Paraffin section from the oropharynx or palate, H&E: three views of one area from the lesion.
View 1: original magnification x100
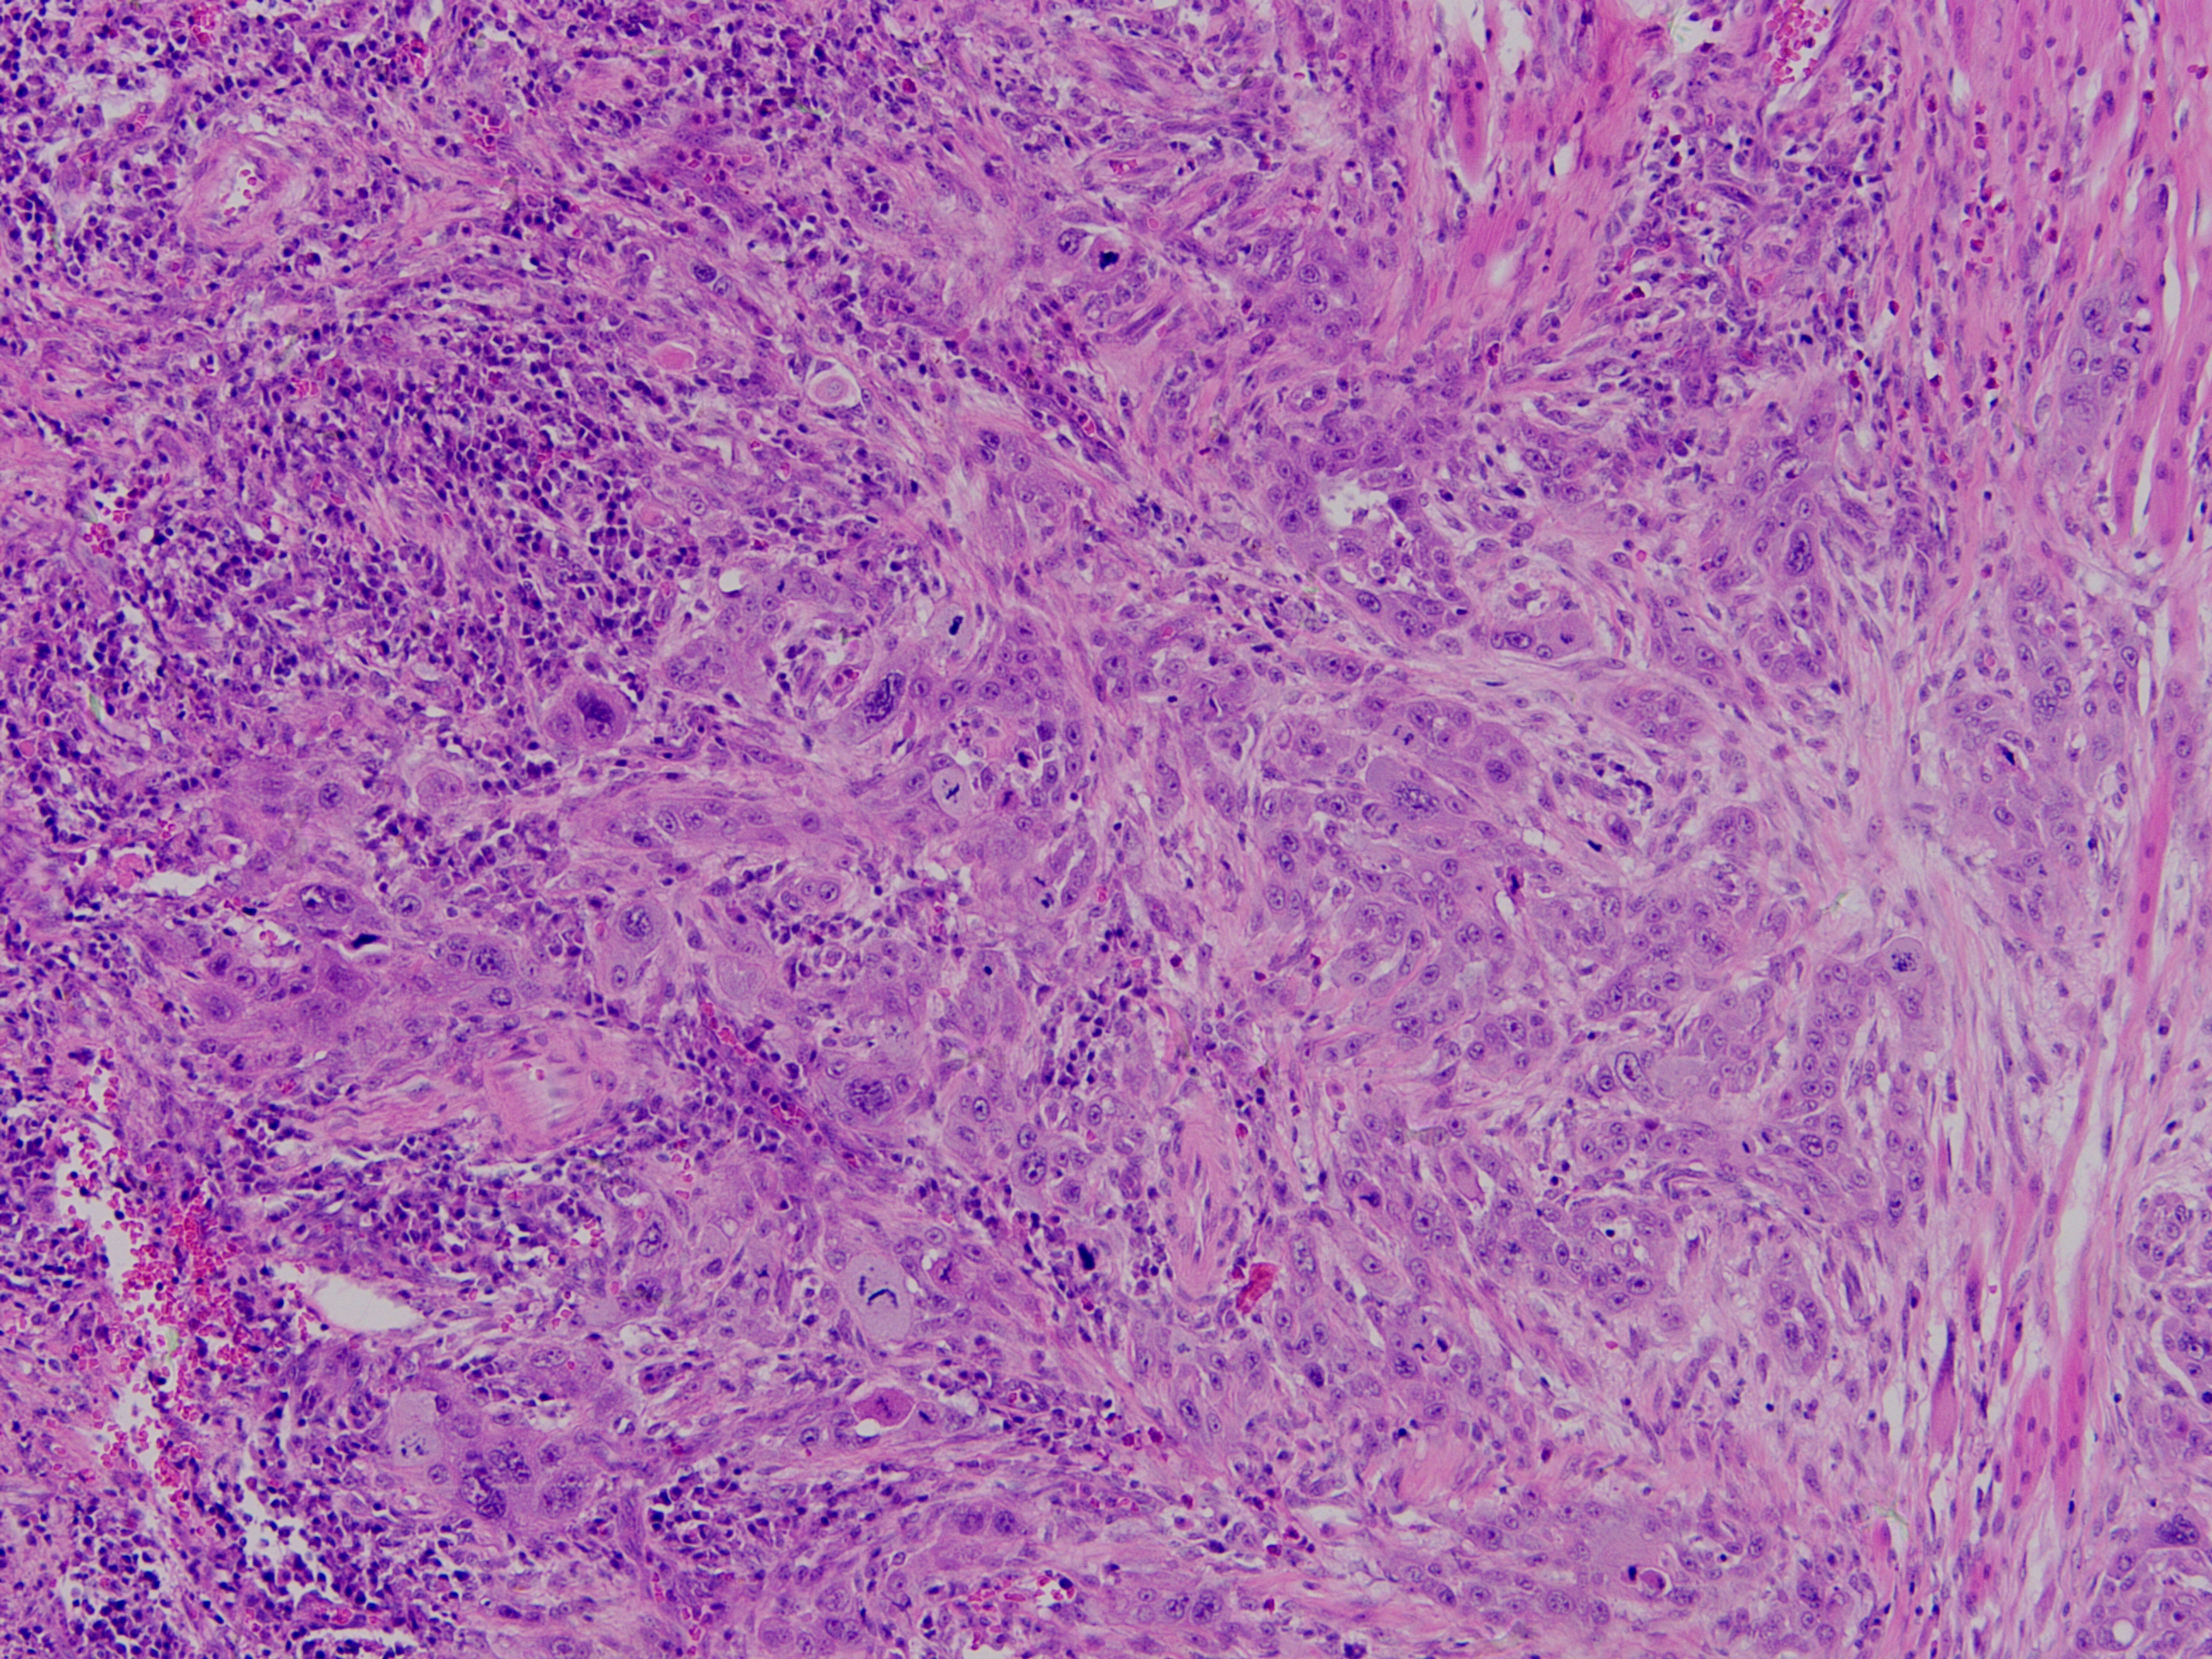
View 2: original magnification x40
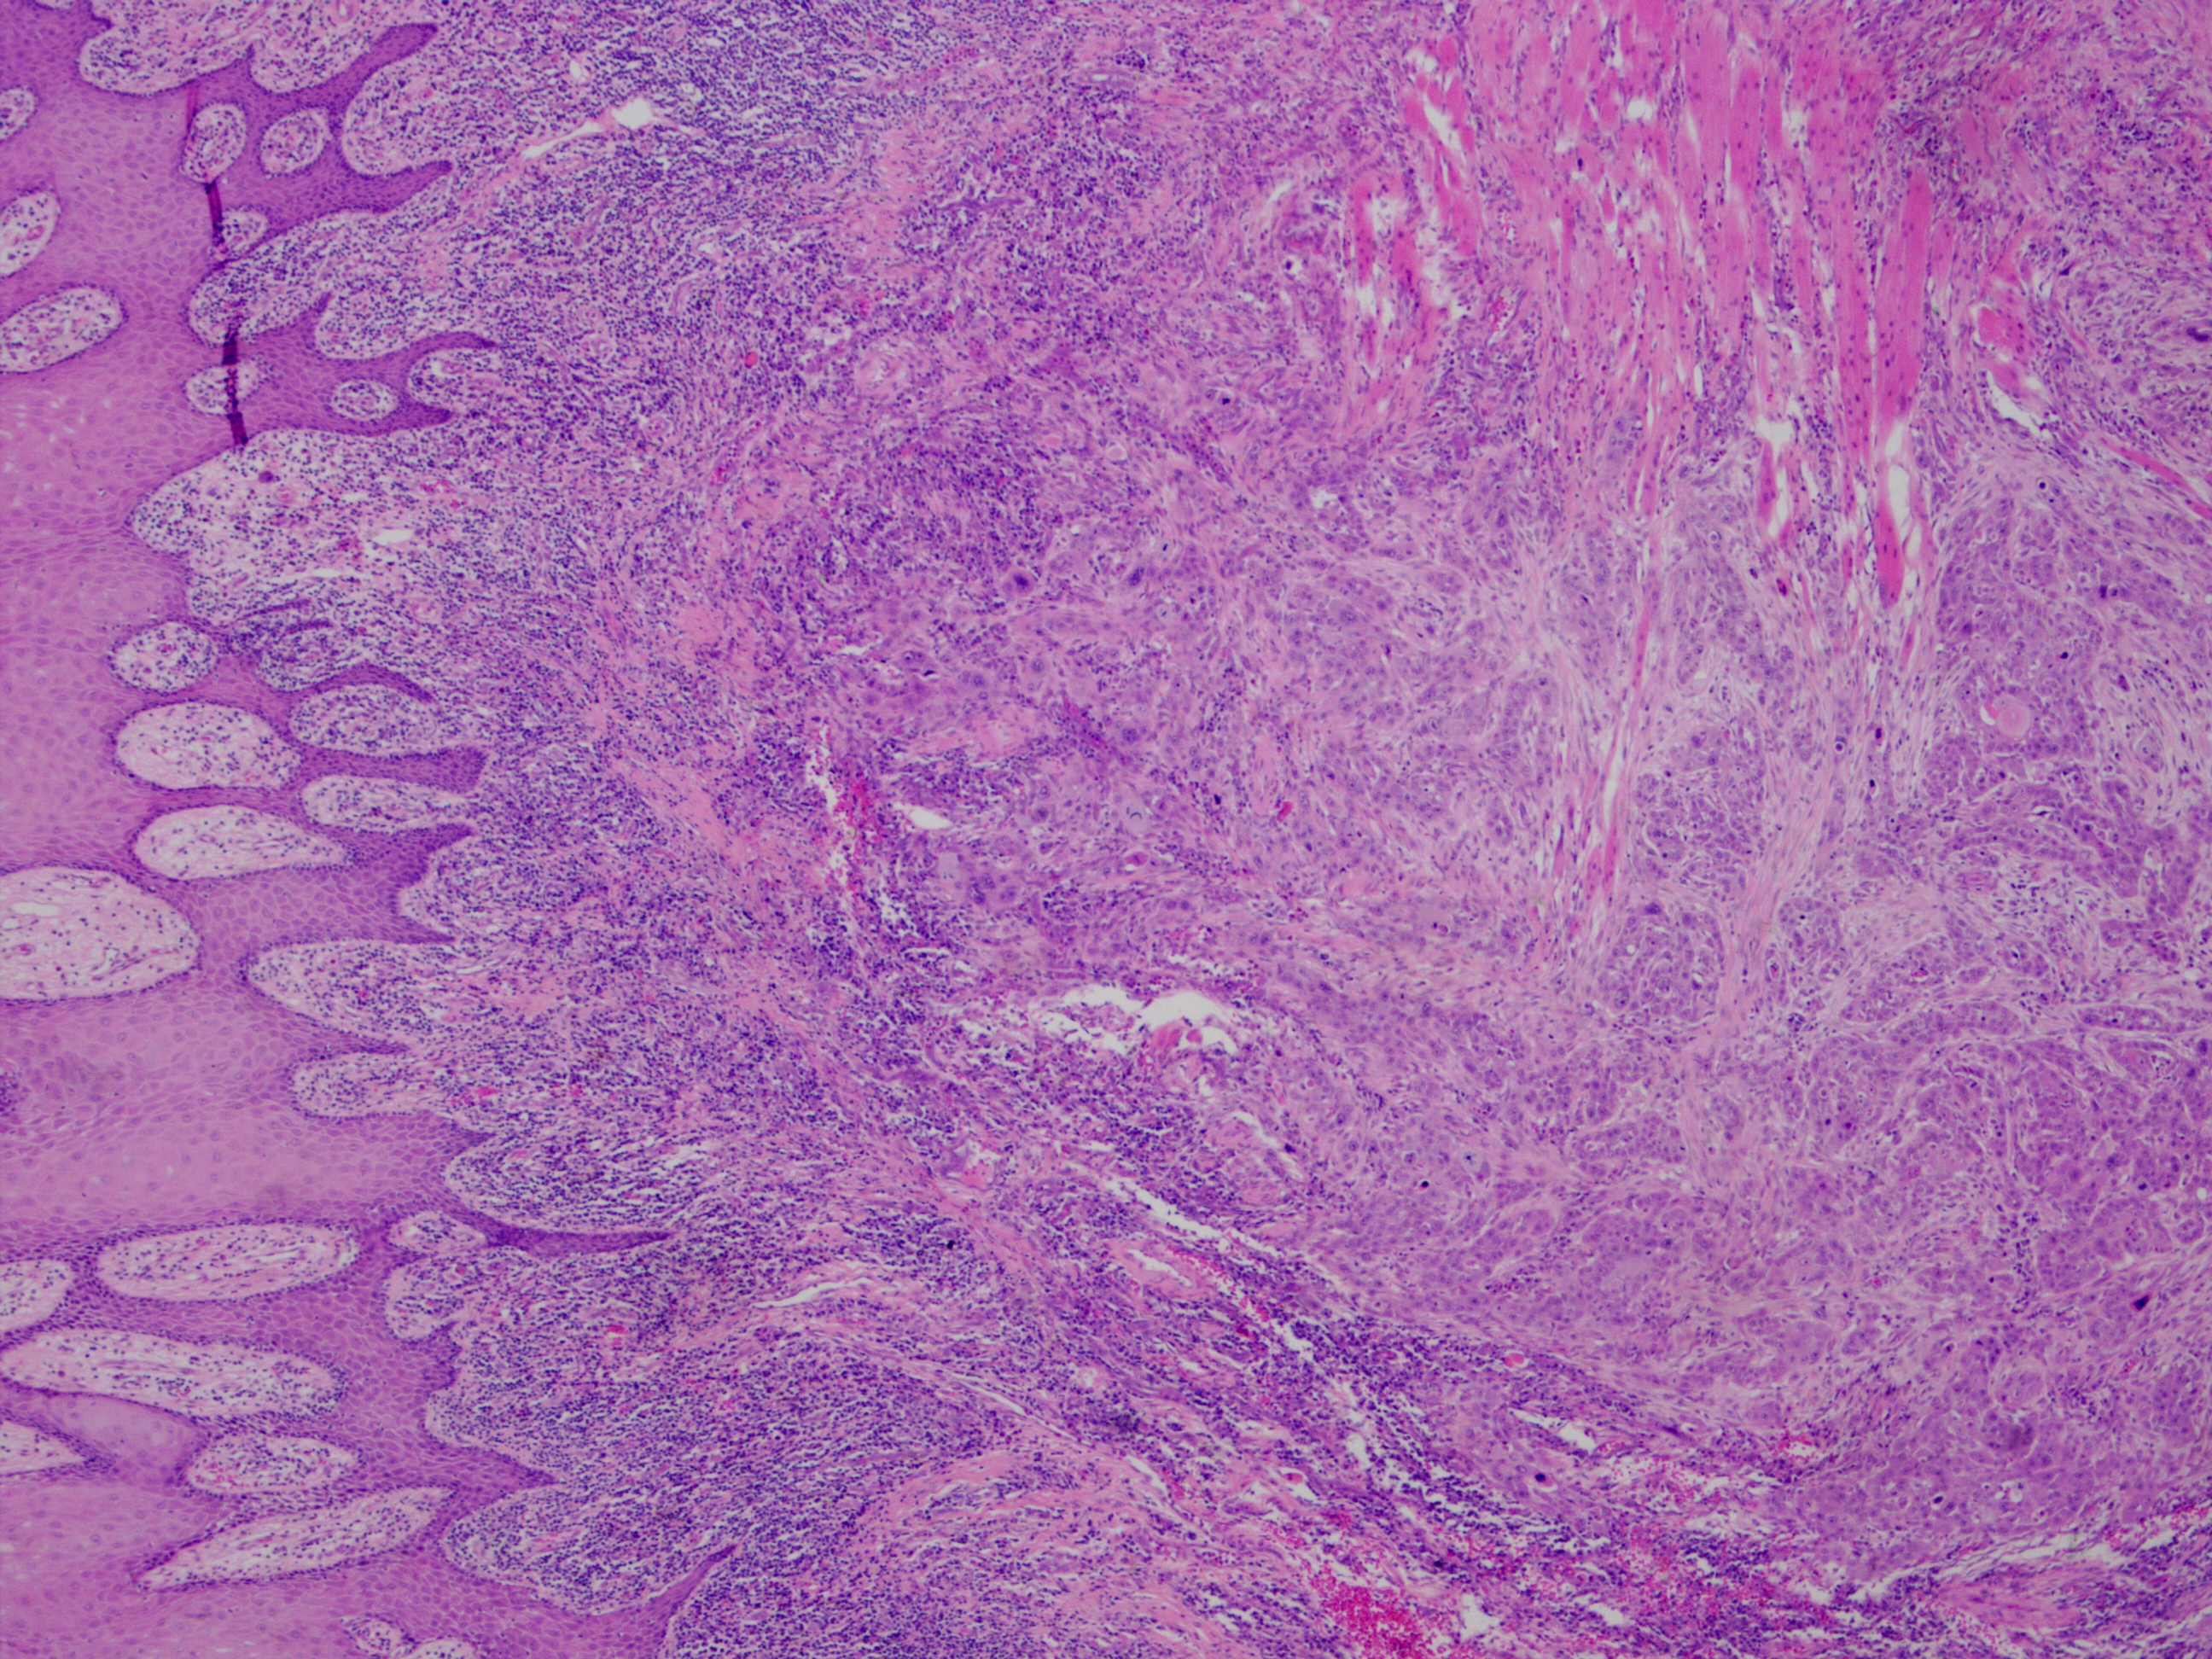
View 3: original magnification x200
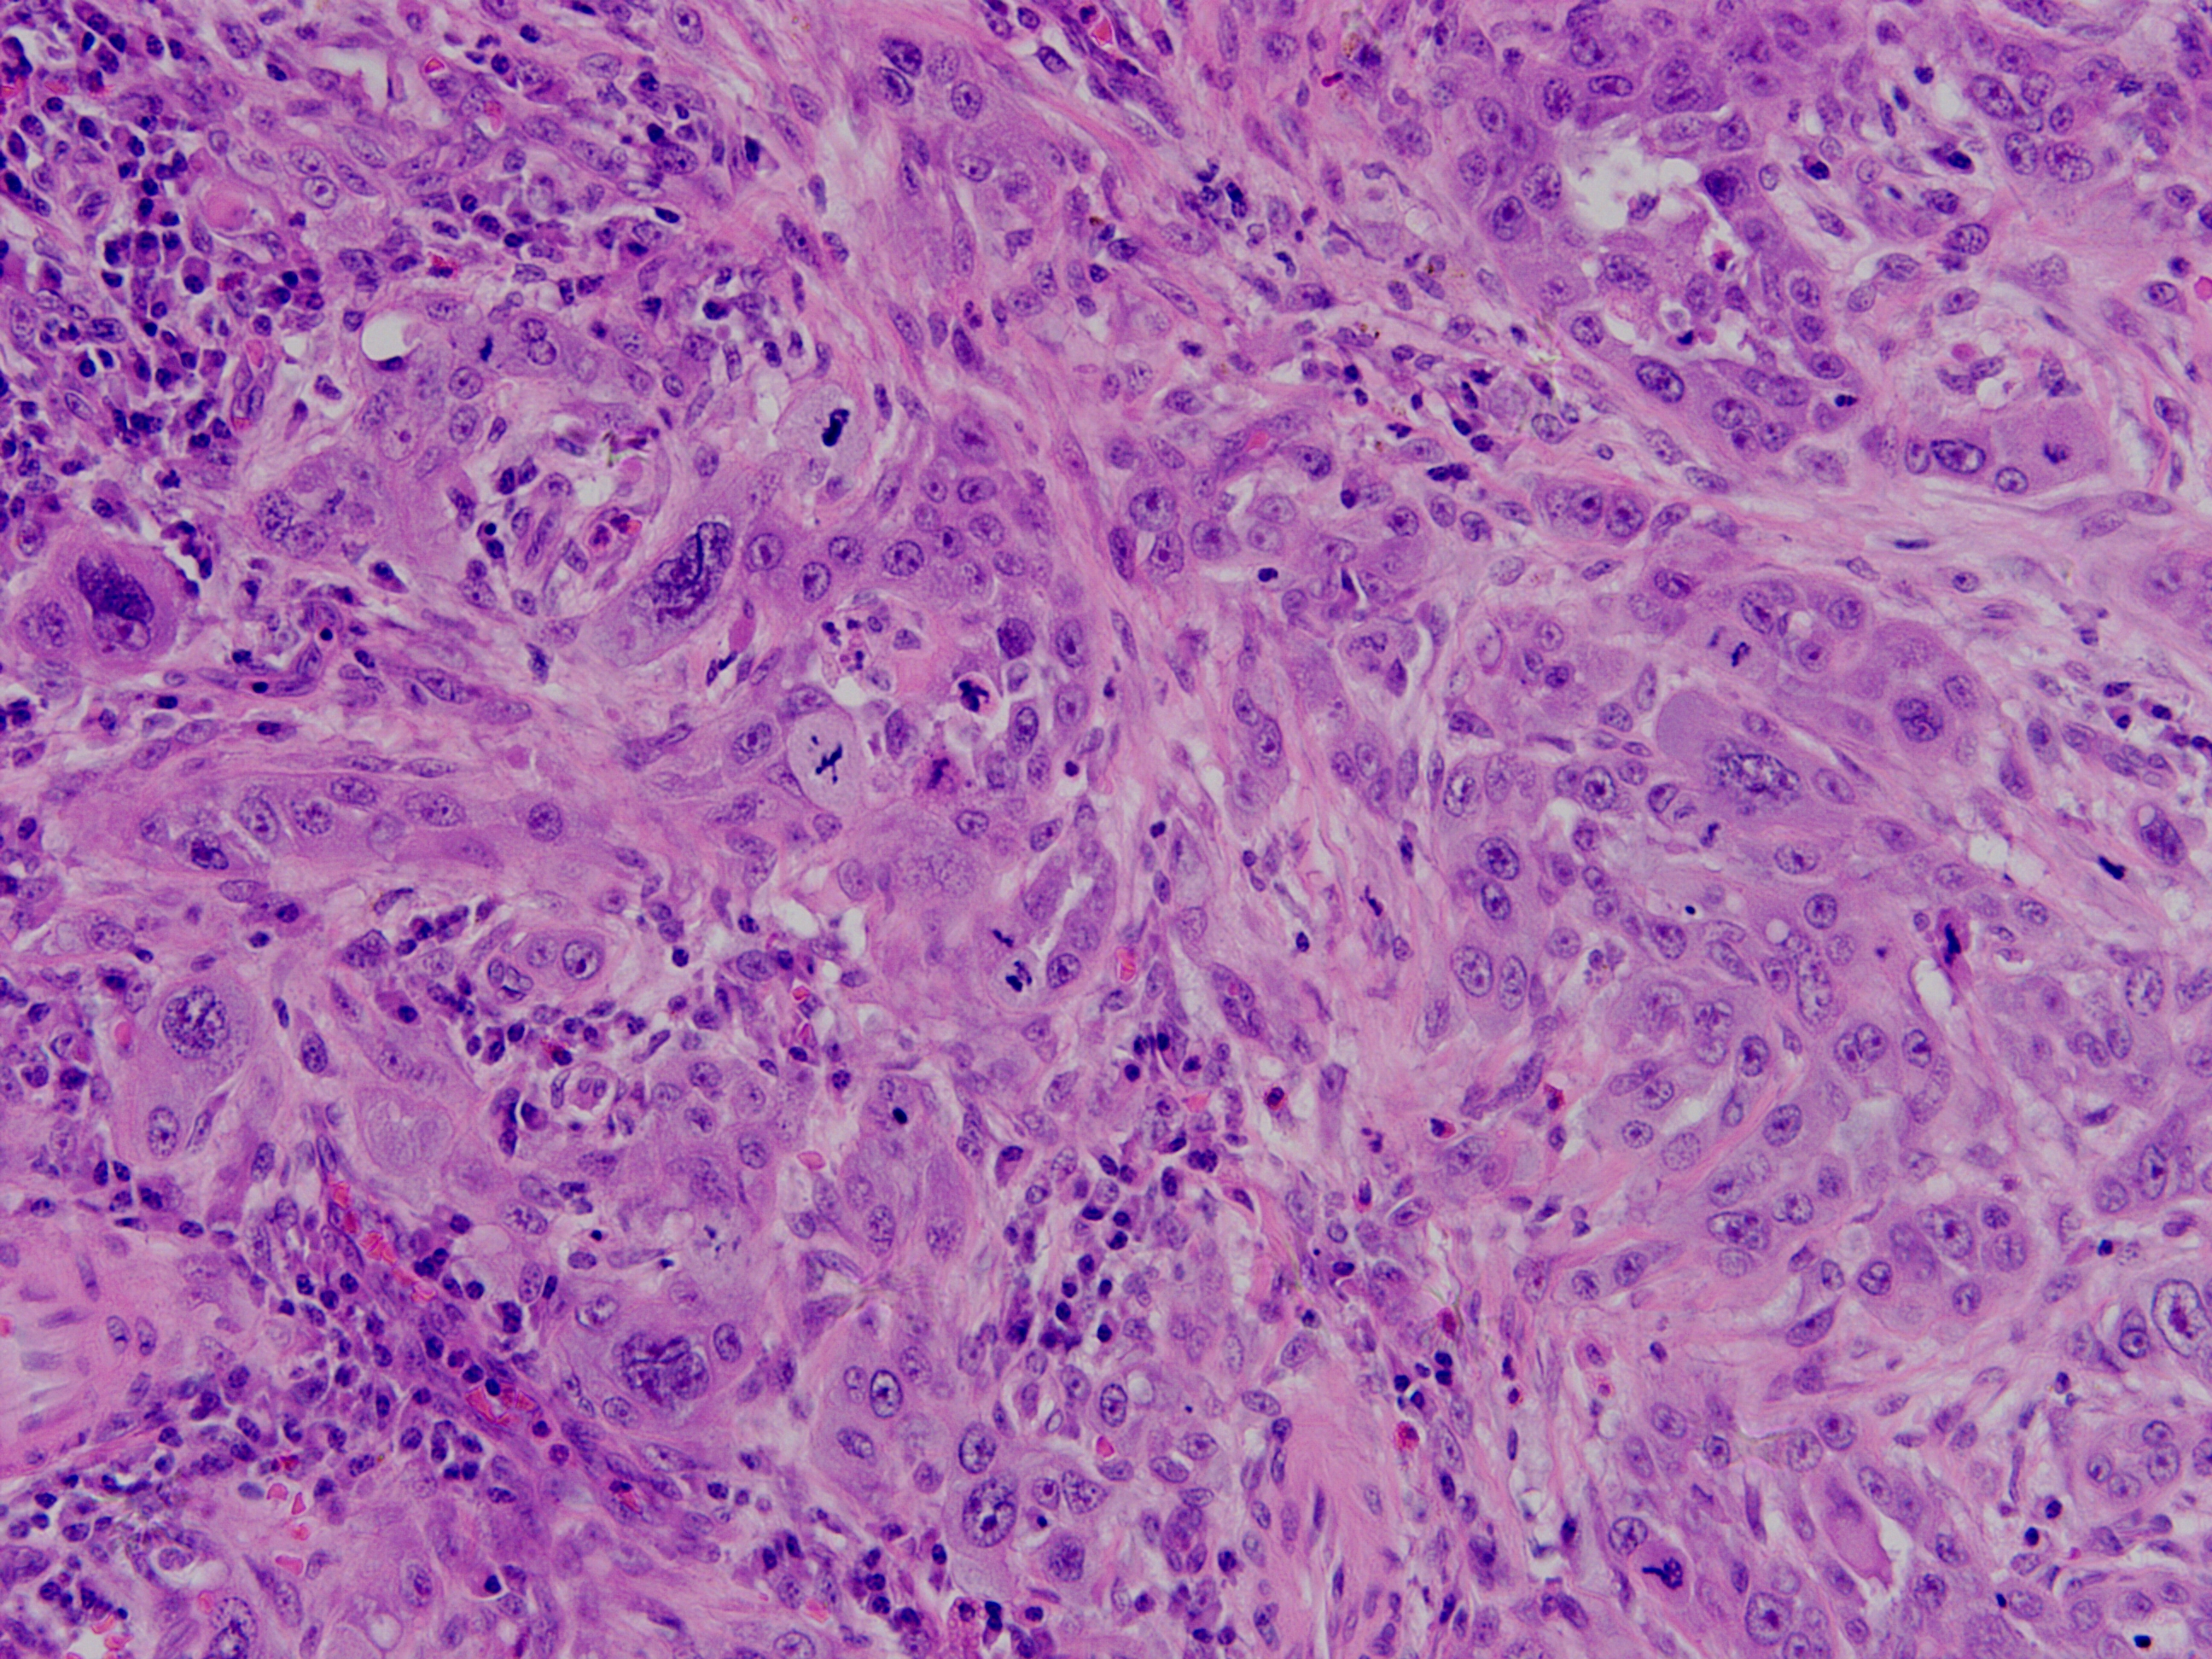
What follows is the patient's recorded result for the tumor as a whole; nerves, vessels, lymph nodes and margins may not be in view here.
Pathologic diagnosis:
Moderately differentiated squamous cell carcinoma of the oropharynx or palate.
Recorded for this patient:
The patient's record lists regional lymph node metastasis. No evidence of perineural invasion or vascular invasion is recorded. The resection margin was recorded as clear of tumor.